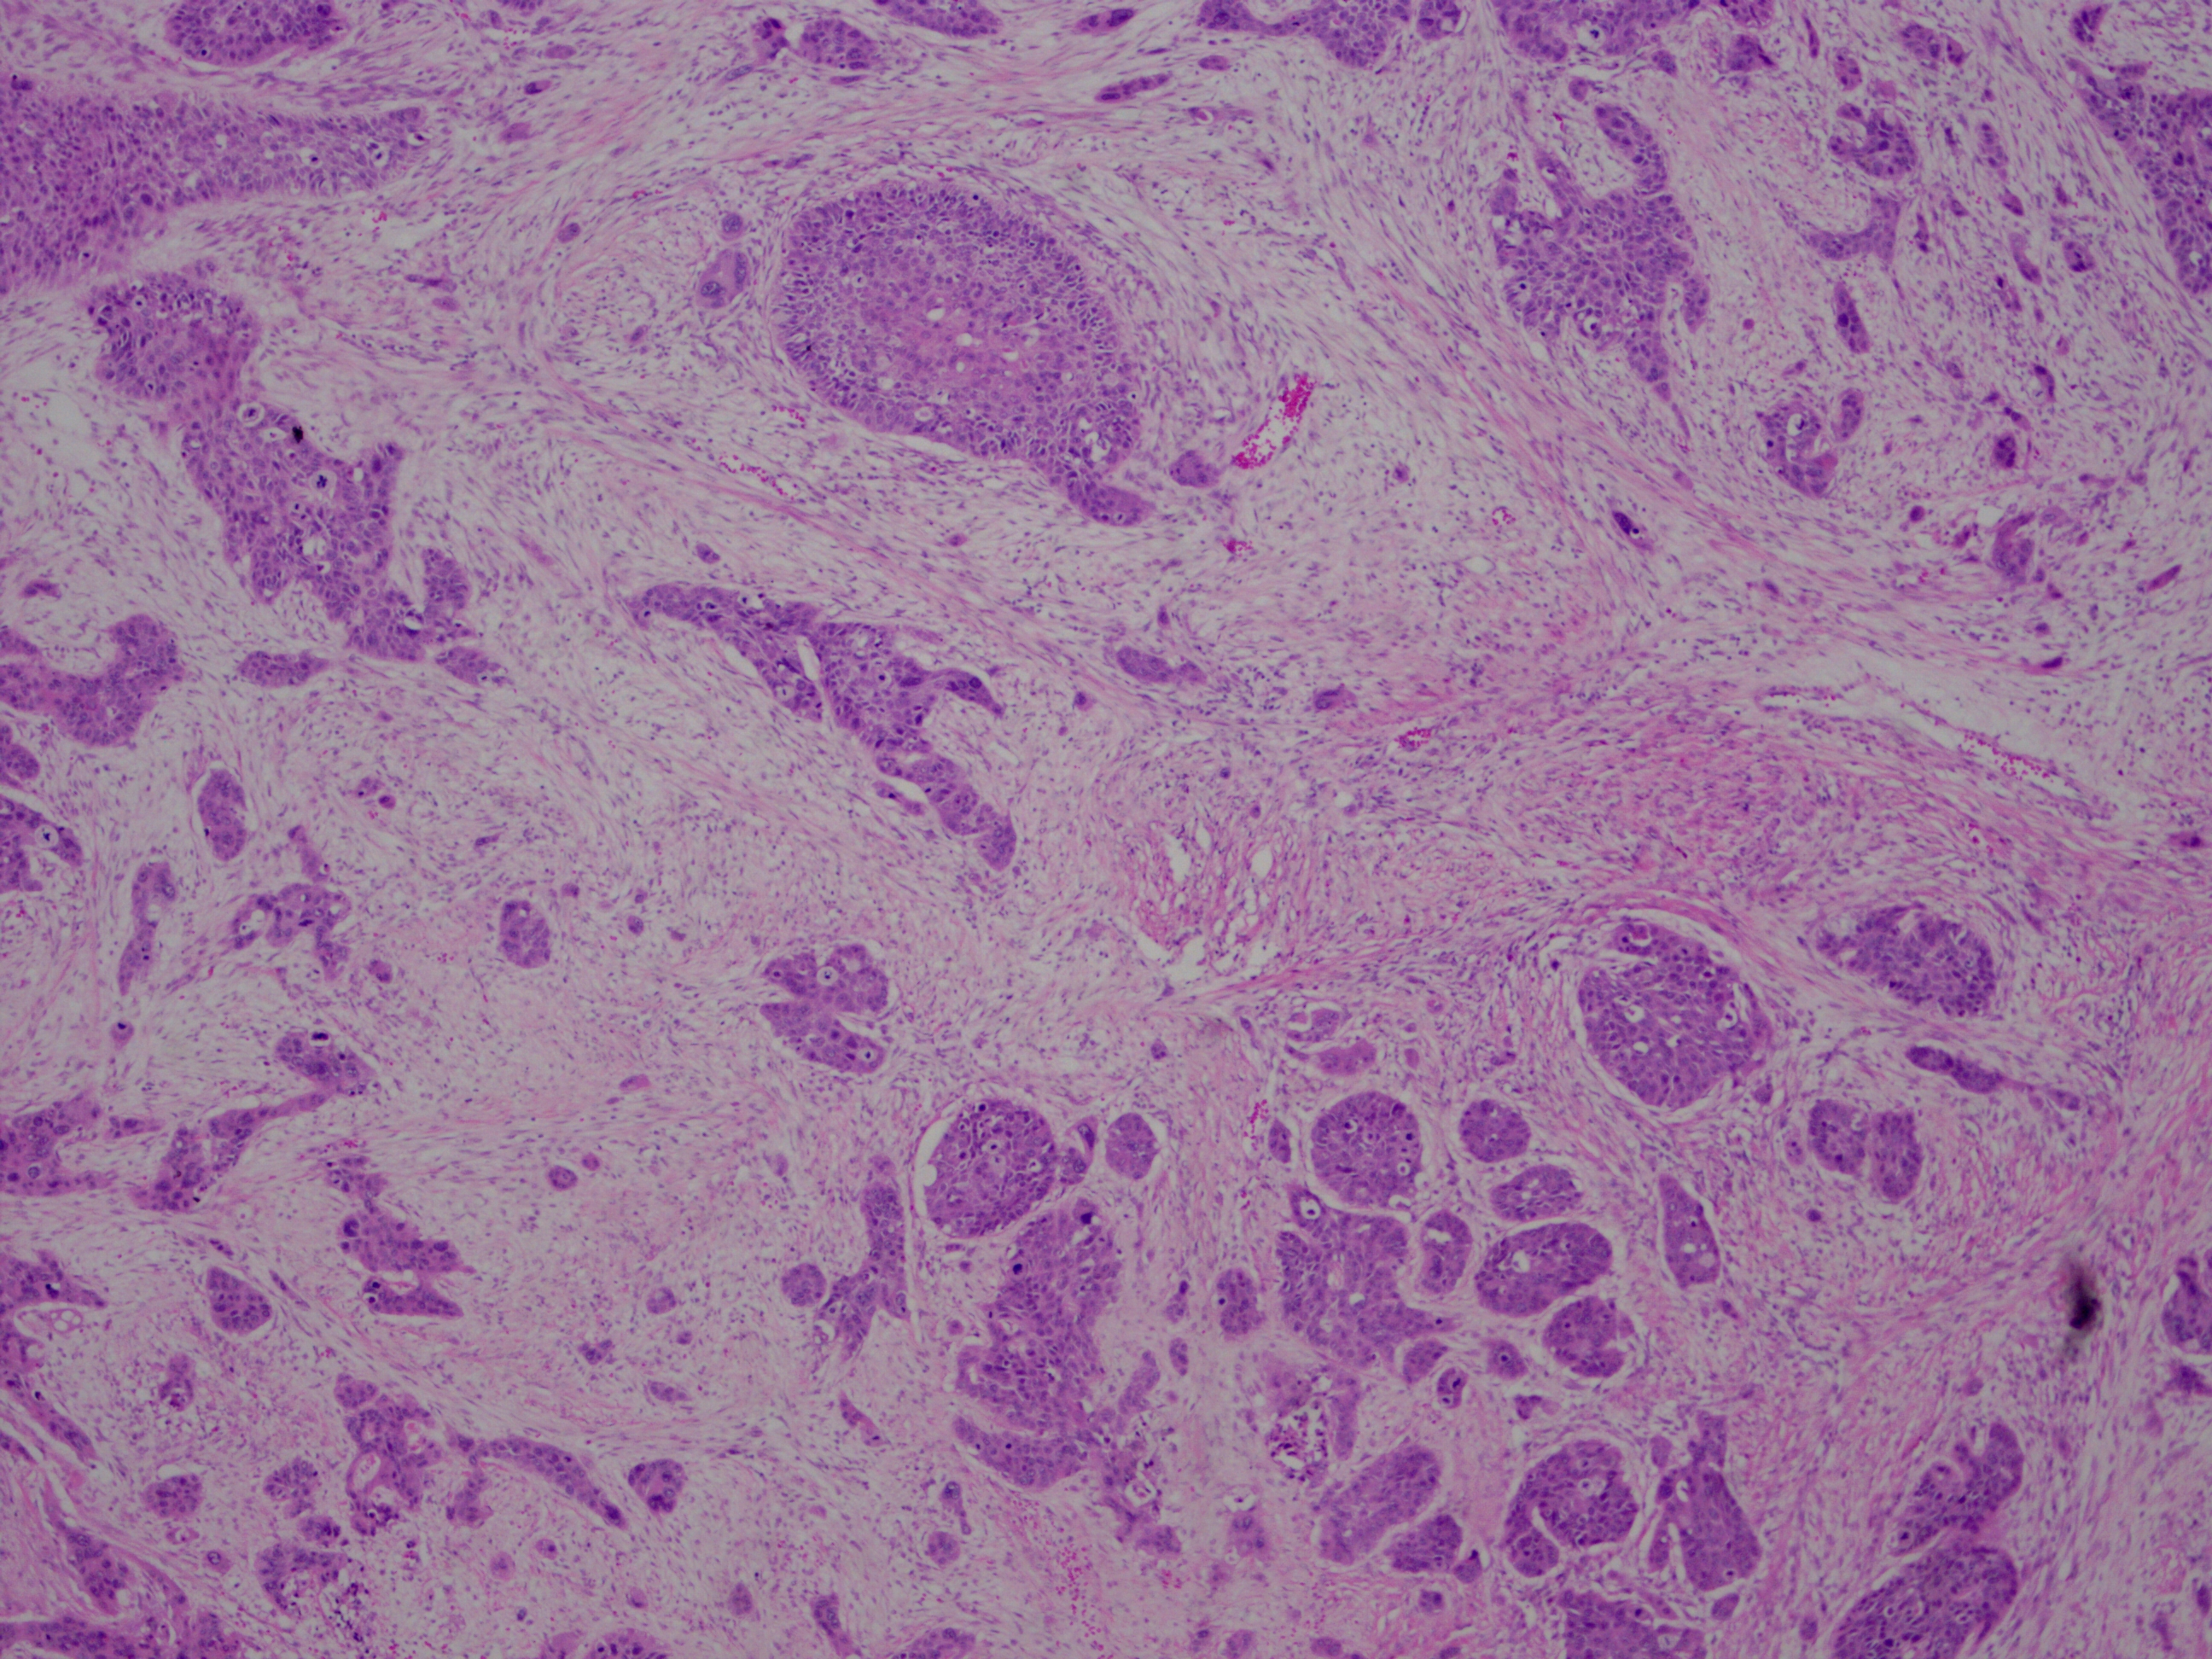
Image 1: H&E stain, 4x objective.
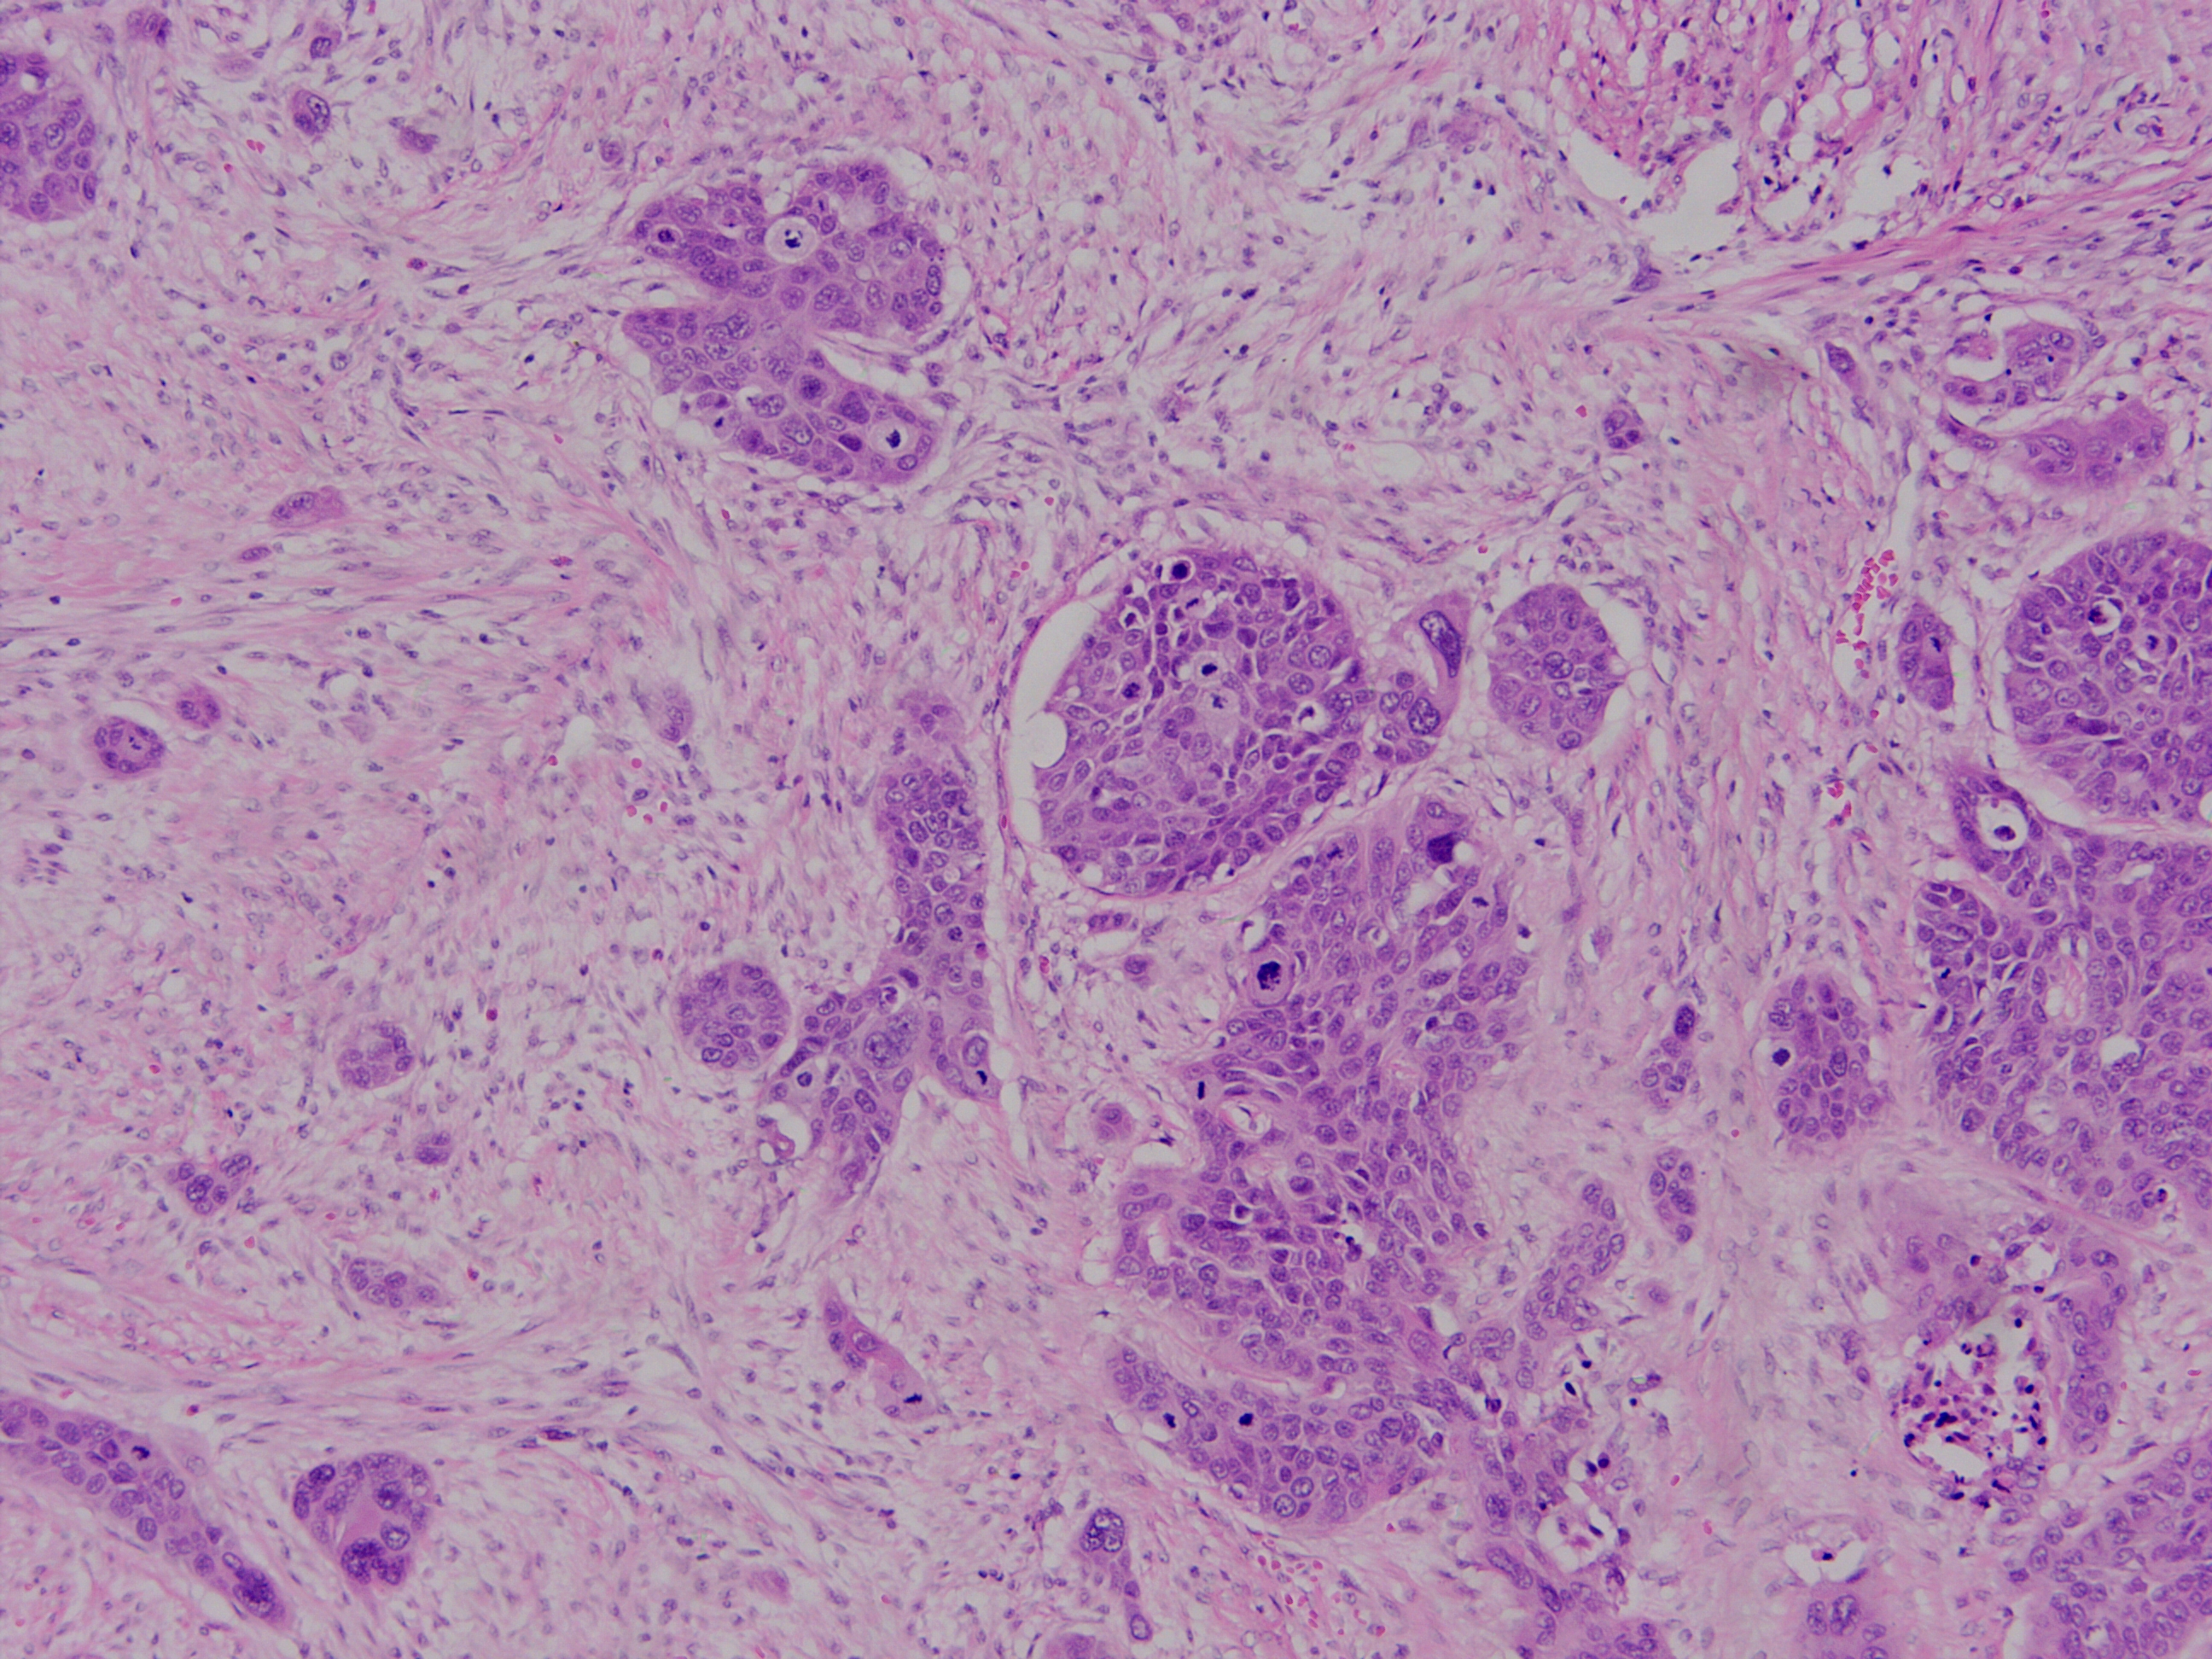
Image 2: H&E stain, 10x objective.
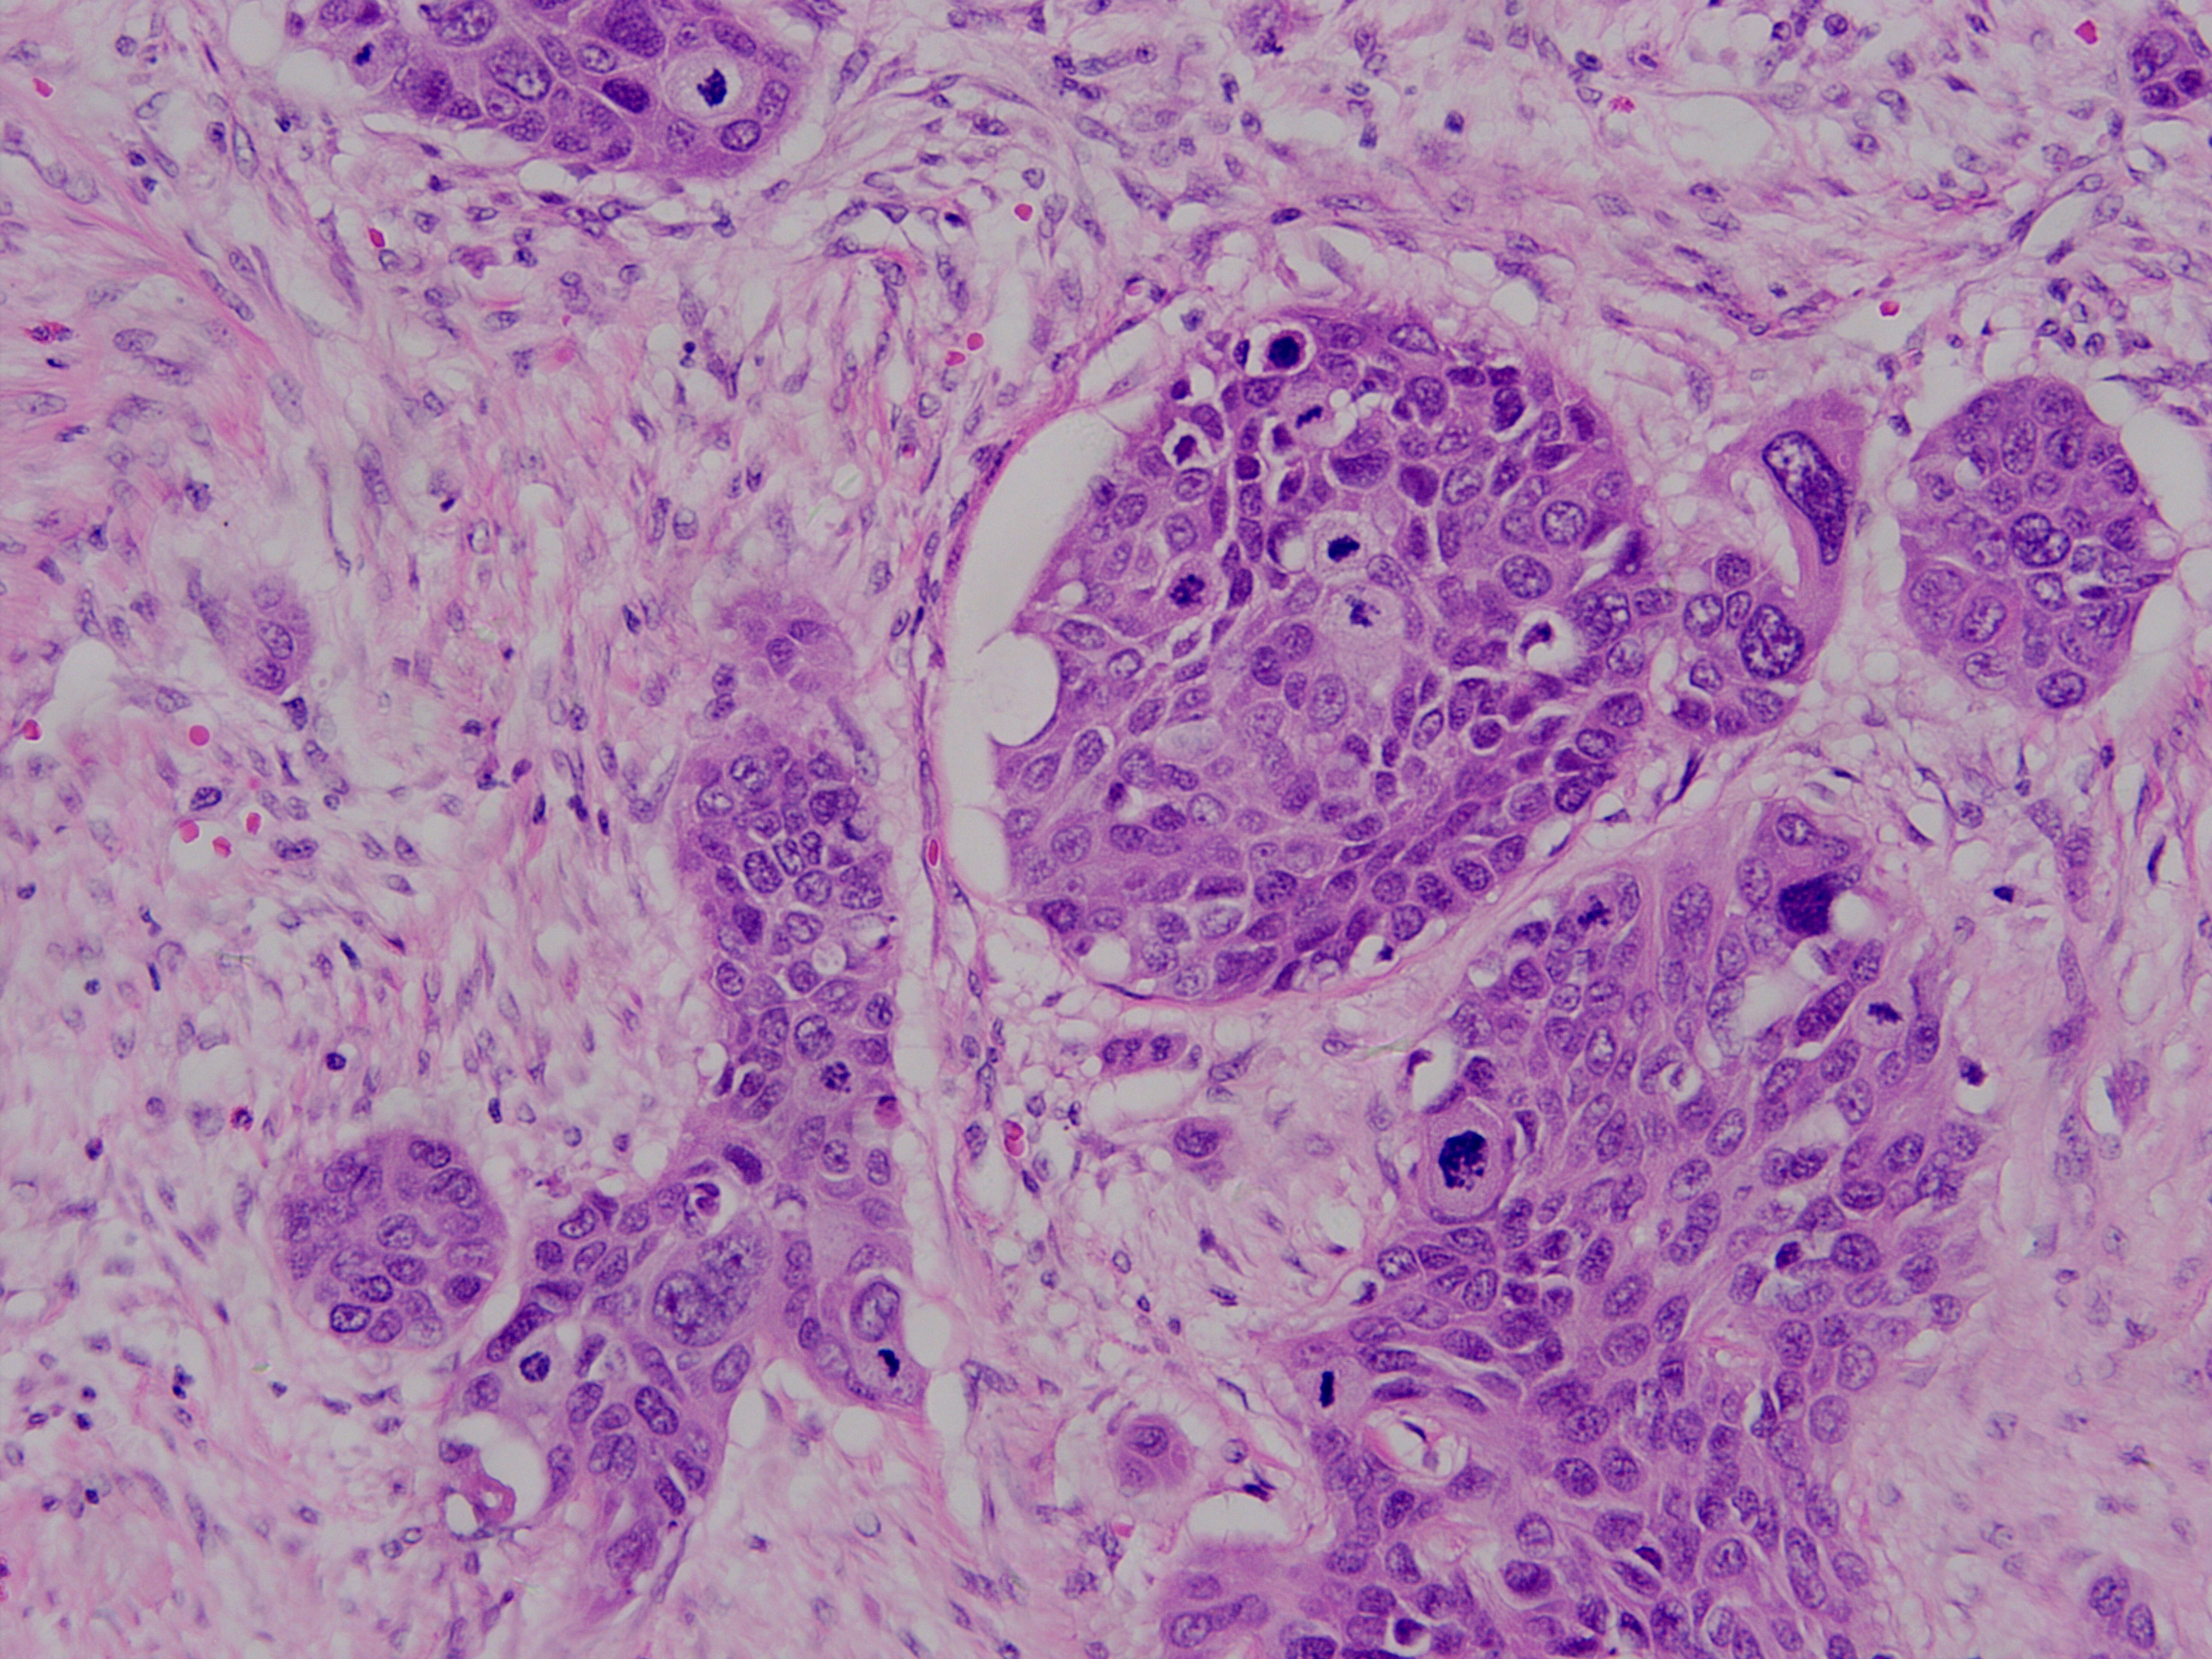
Image 3: H&E stain, 20x objective.
Histology of a lesion of the gingiva or jaw (H&E). The pathologist photographed the central part of the tumor.
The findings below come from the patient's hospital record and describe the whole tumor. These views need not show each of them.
The patient's tumor was reported as poorly differentiated oral squamous cell carcinoma. The record does not list perineural invasion (PNI), intravascular tumor emboli or regional lymph node metastasis. The surgical margin was recorded as clear of tumor.